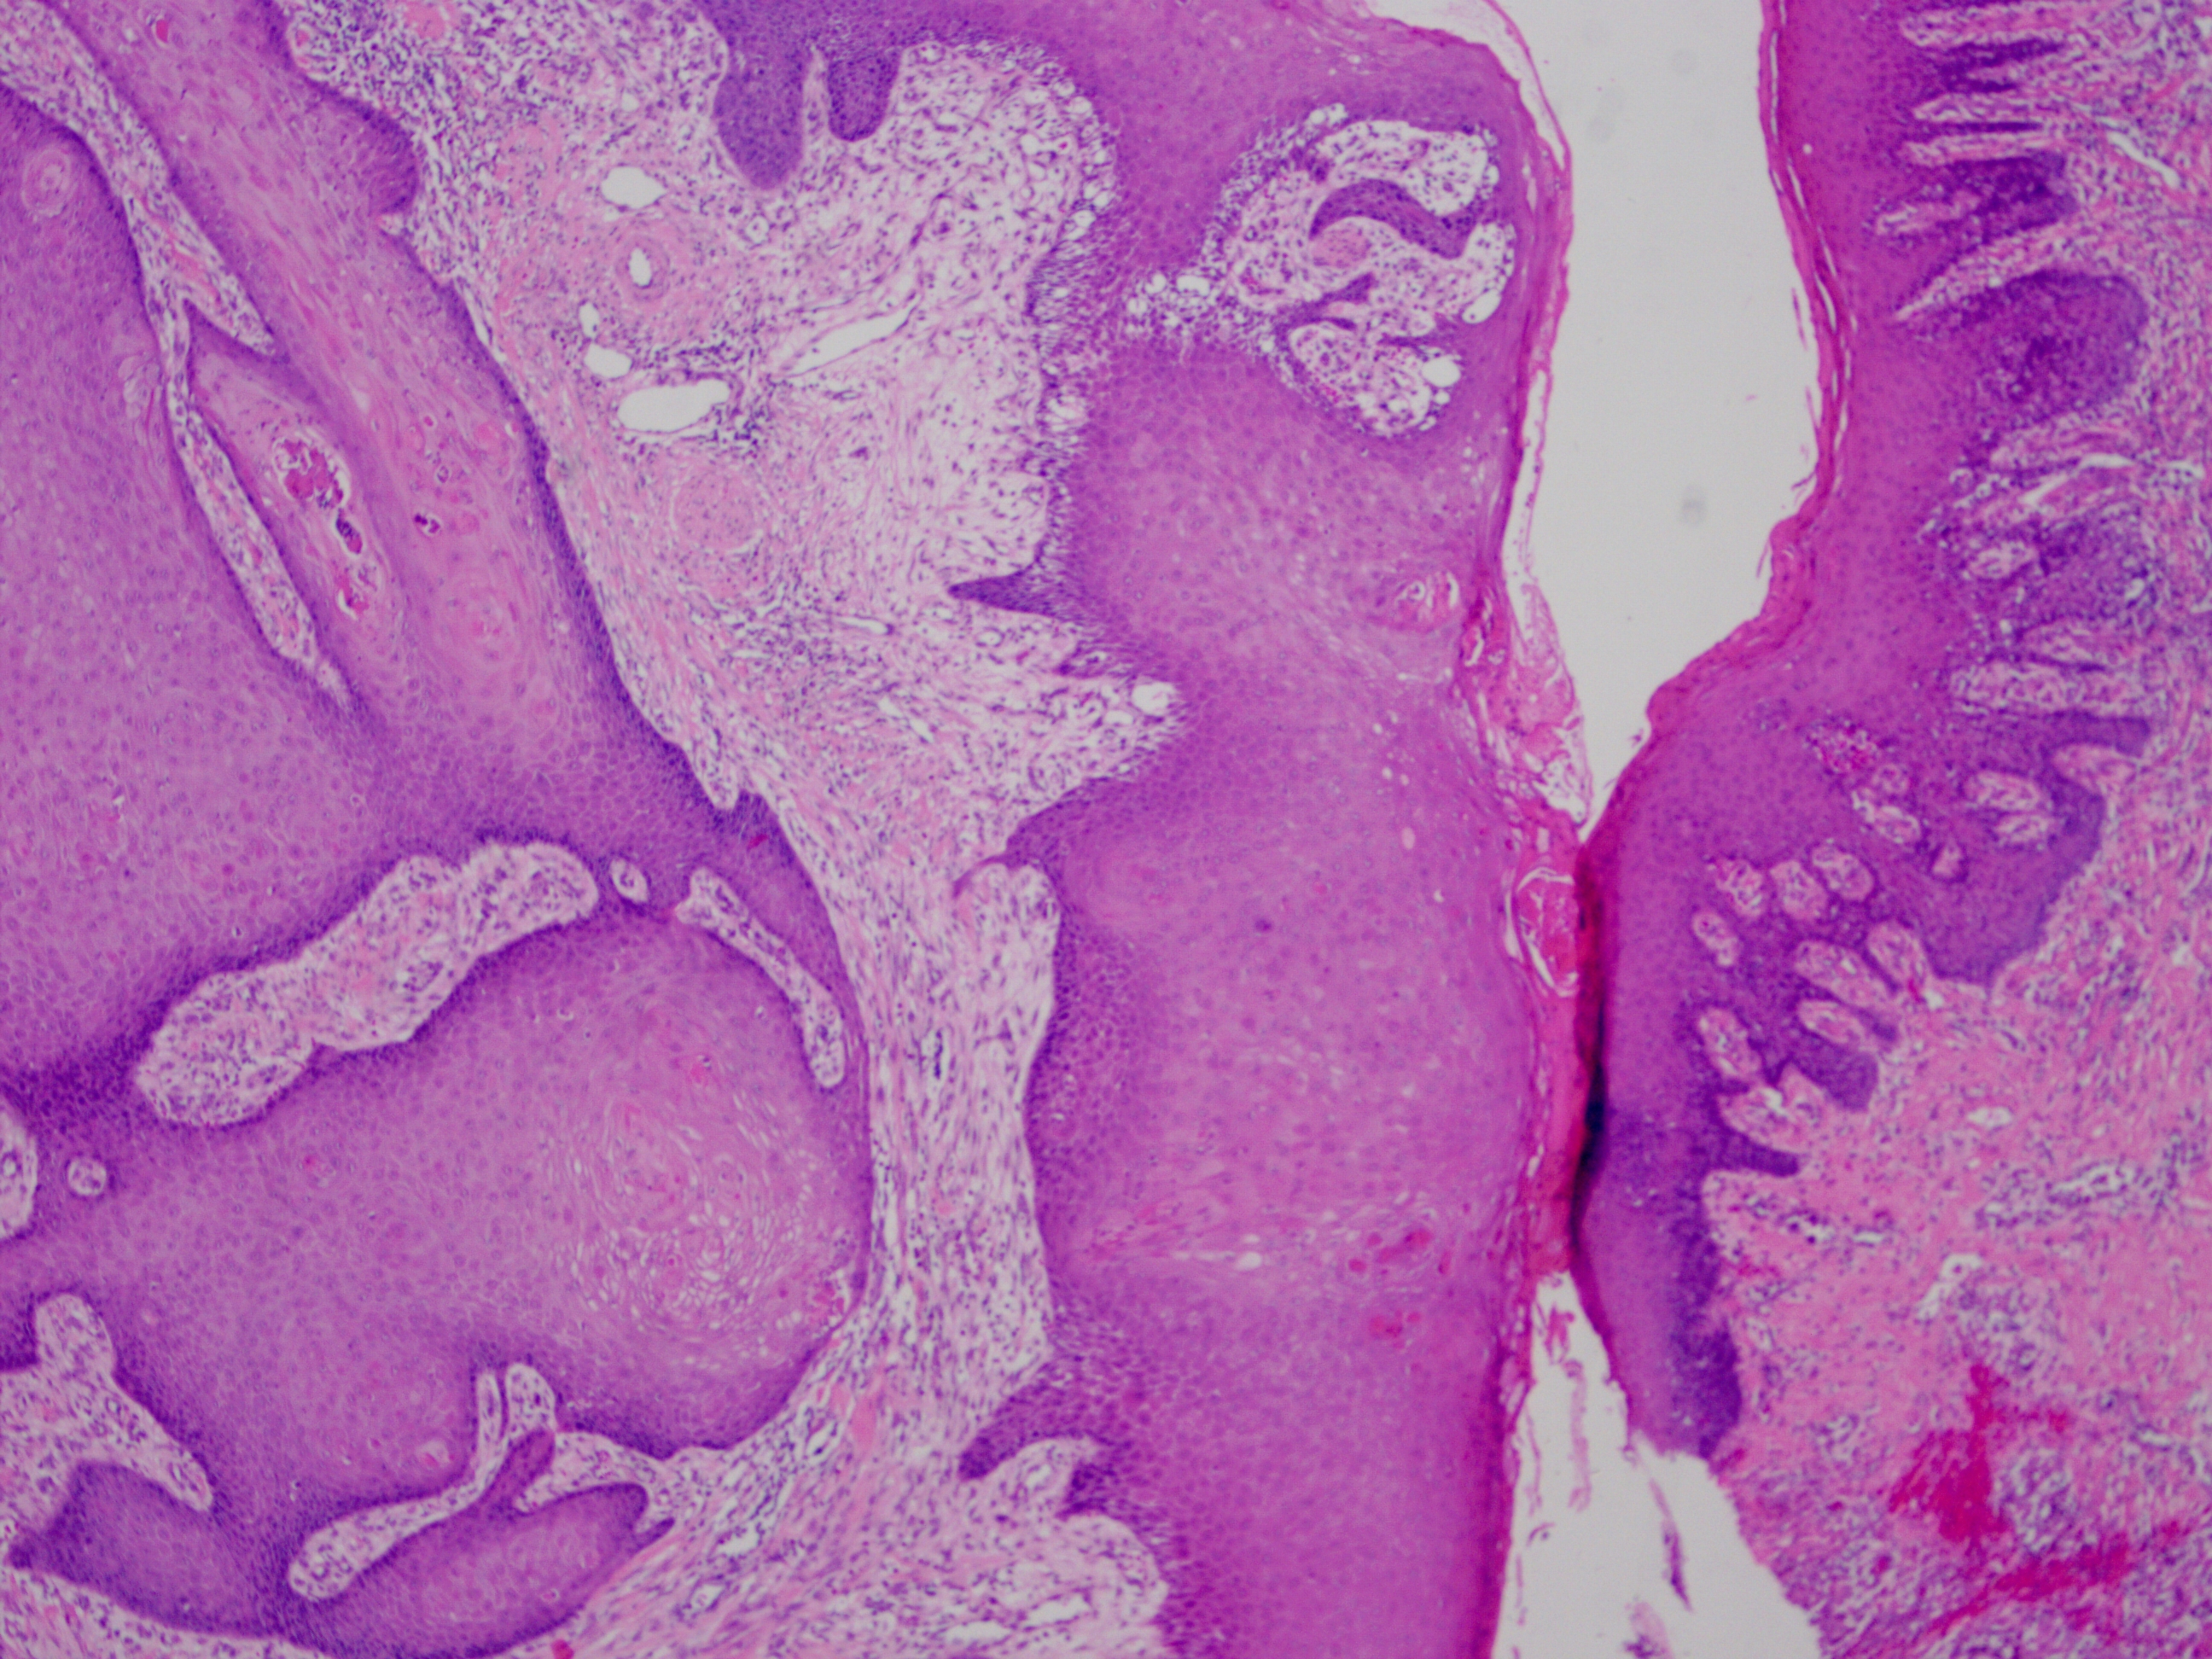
(H&E, ×40)
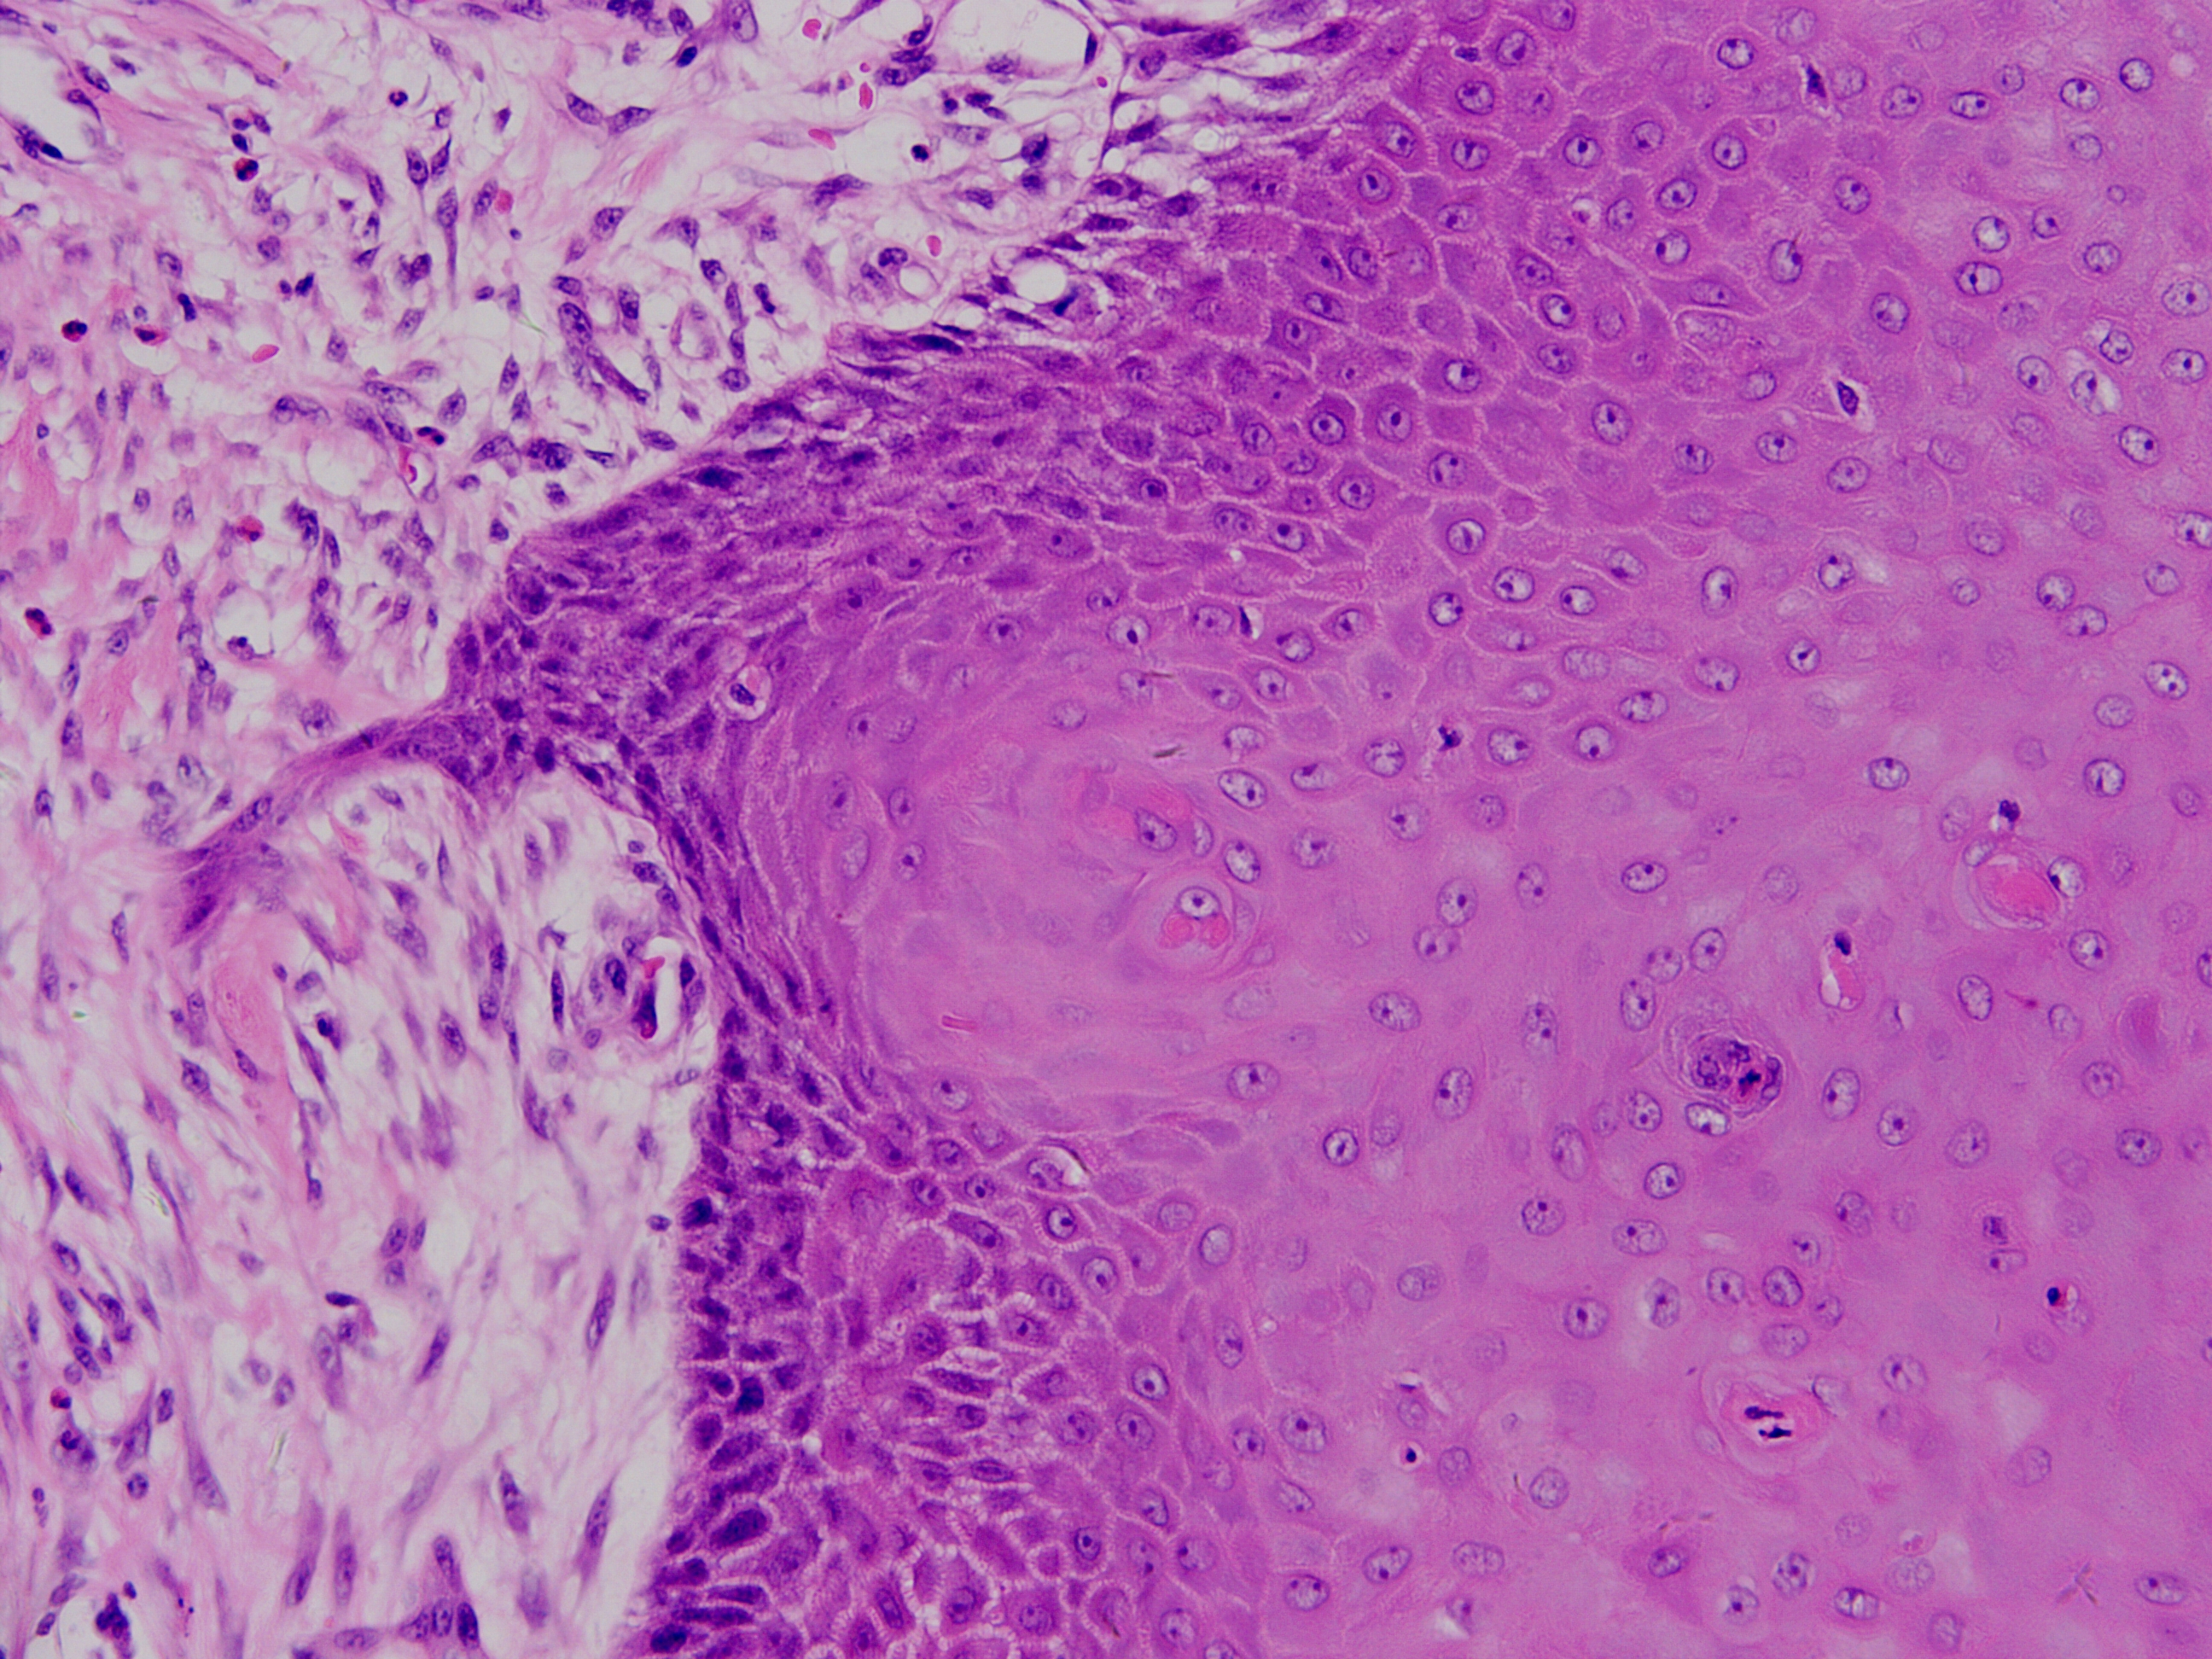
(H&E, ×200)
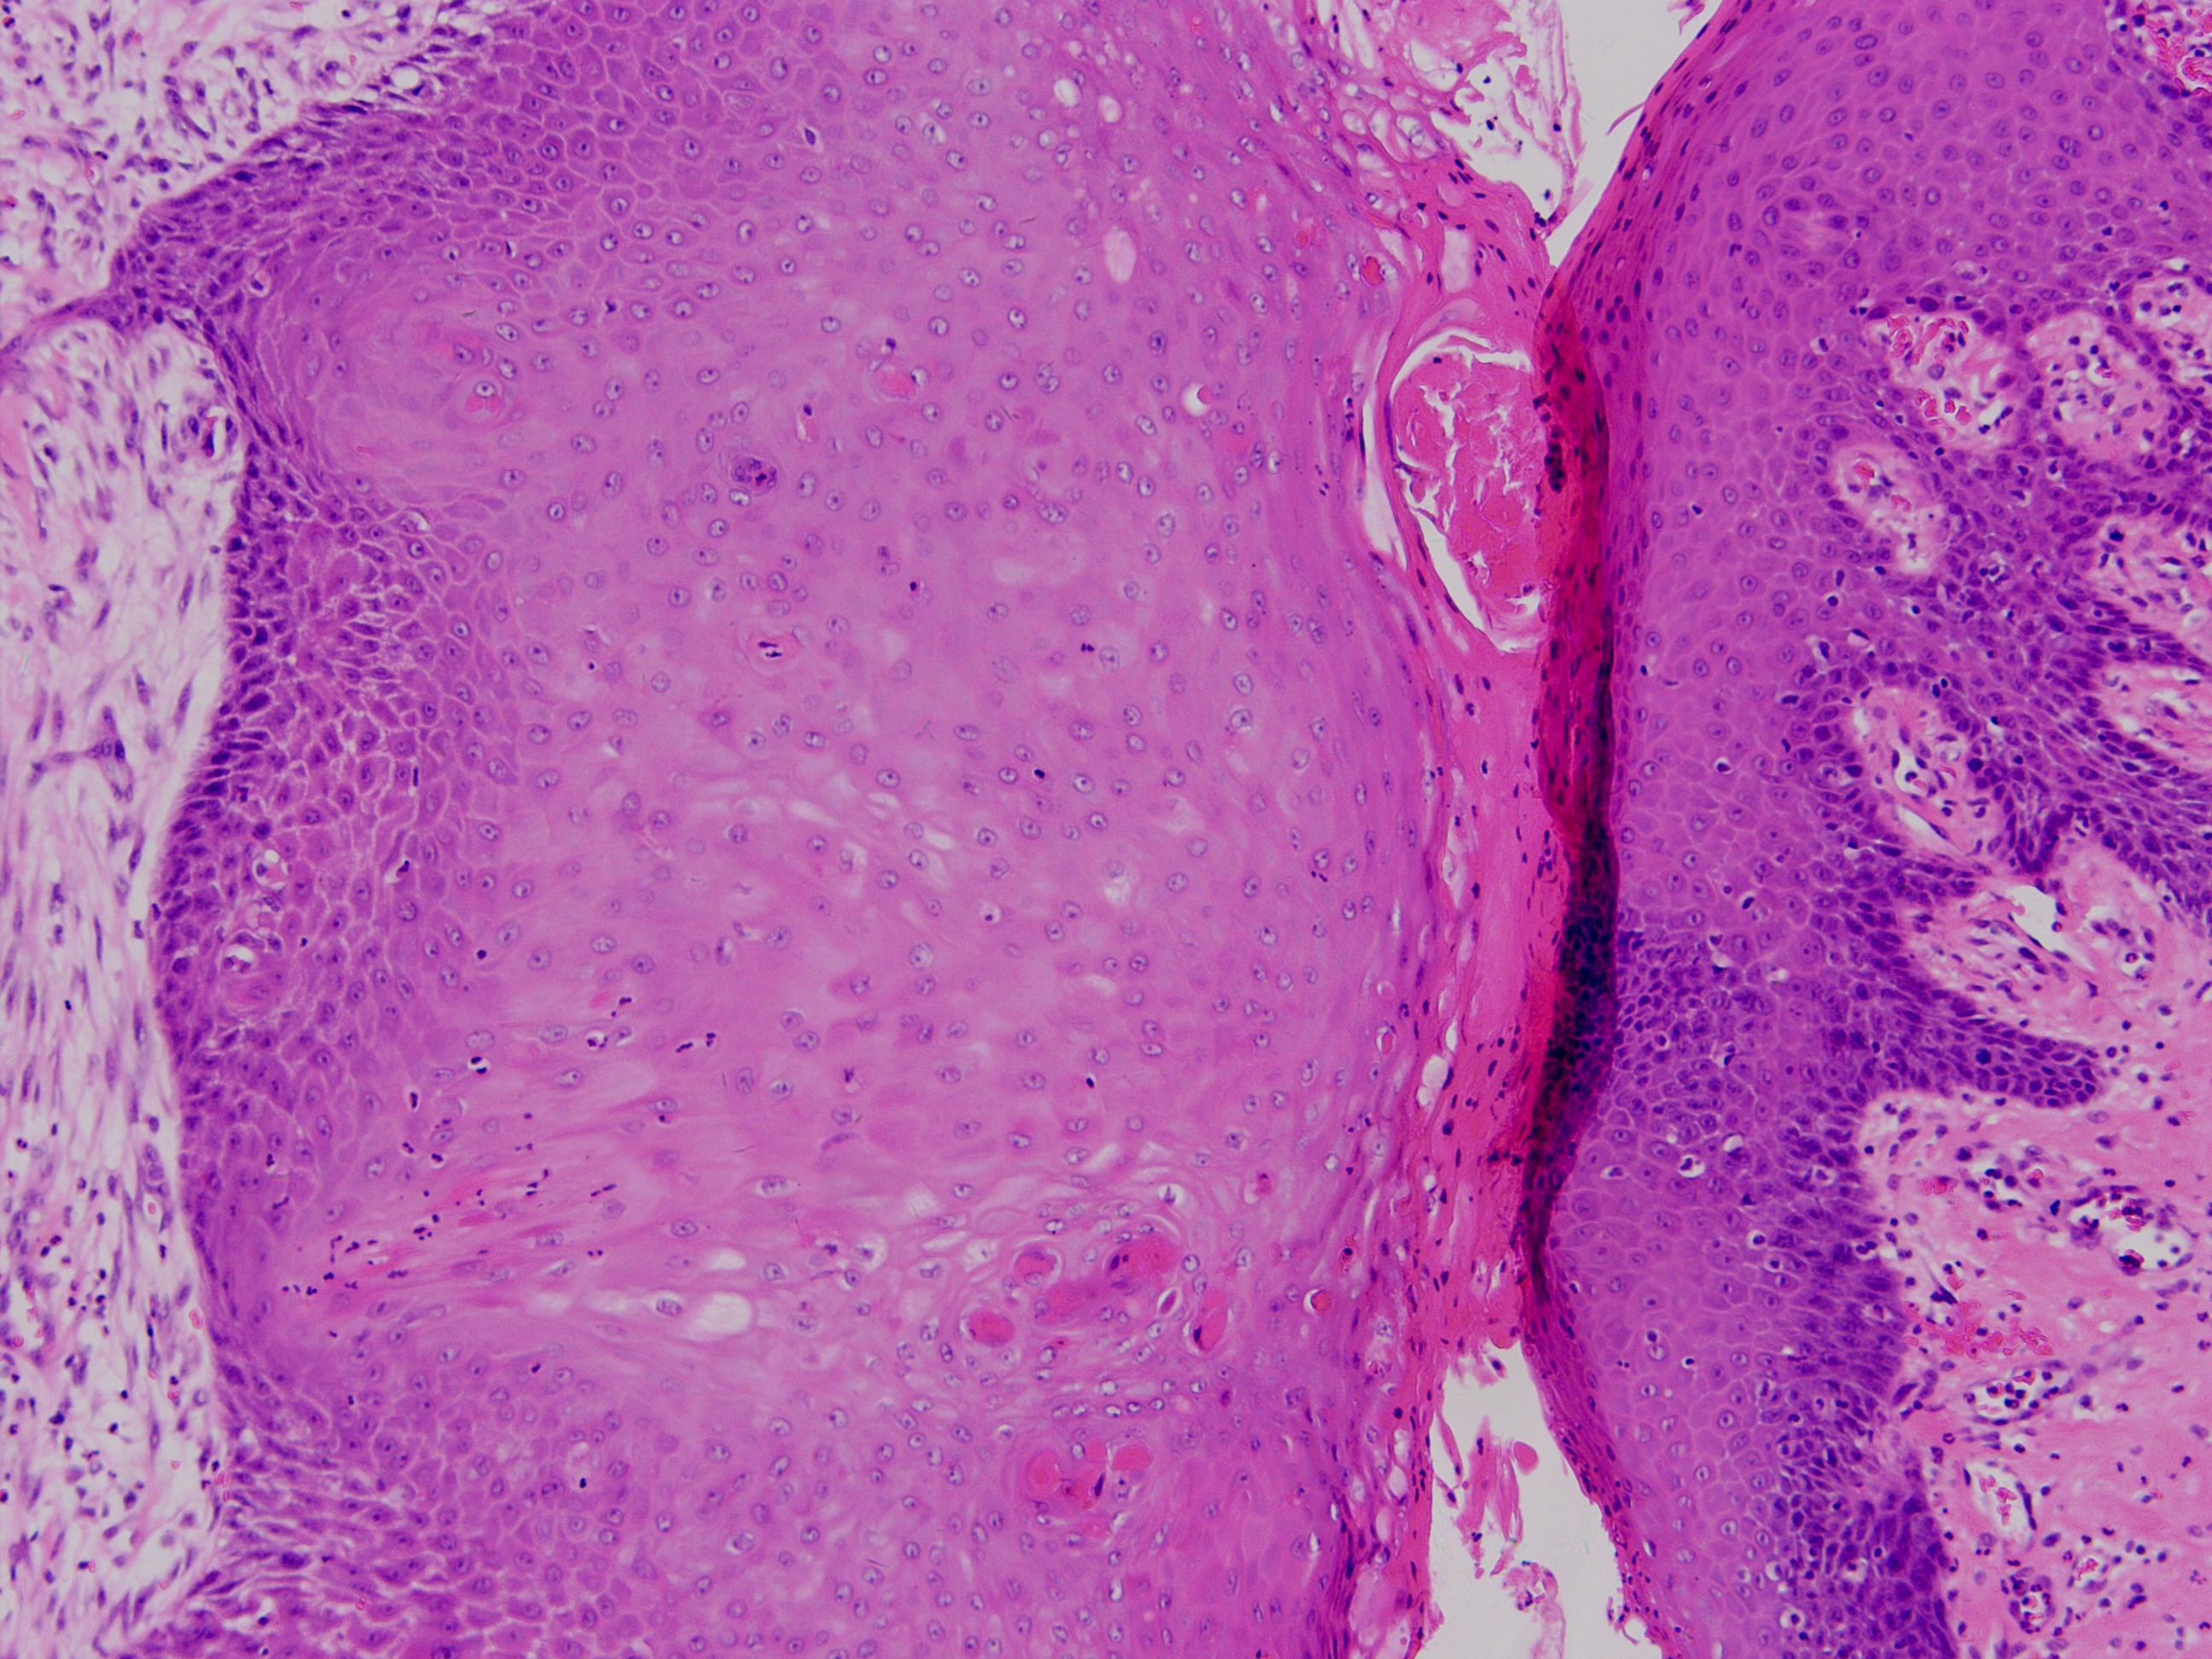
(H&E, ×100)
Light microscopy, hematoxylin and eosin stain, tissue from the gingiva or jaw. In view is the lesion.
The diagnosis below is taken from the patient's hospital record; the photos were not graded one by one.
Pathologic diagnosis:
Squamous cell carcinoma, well differentiated.